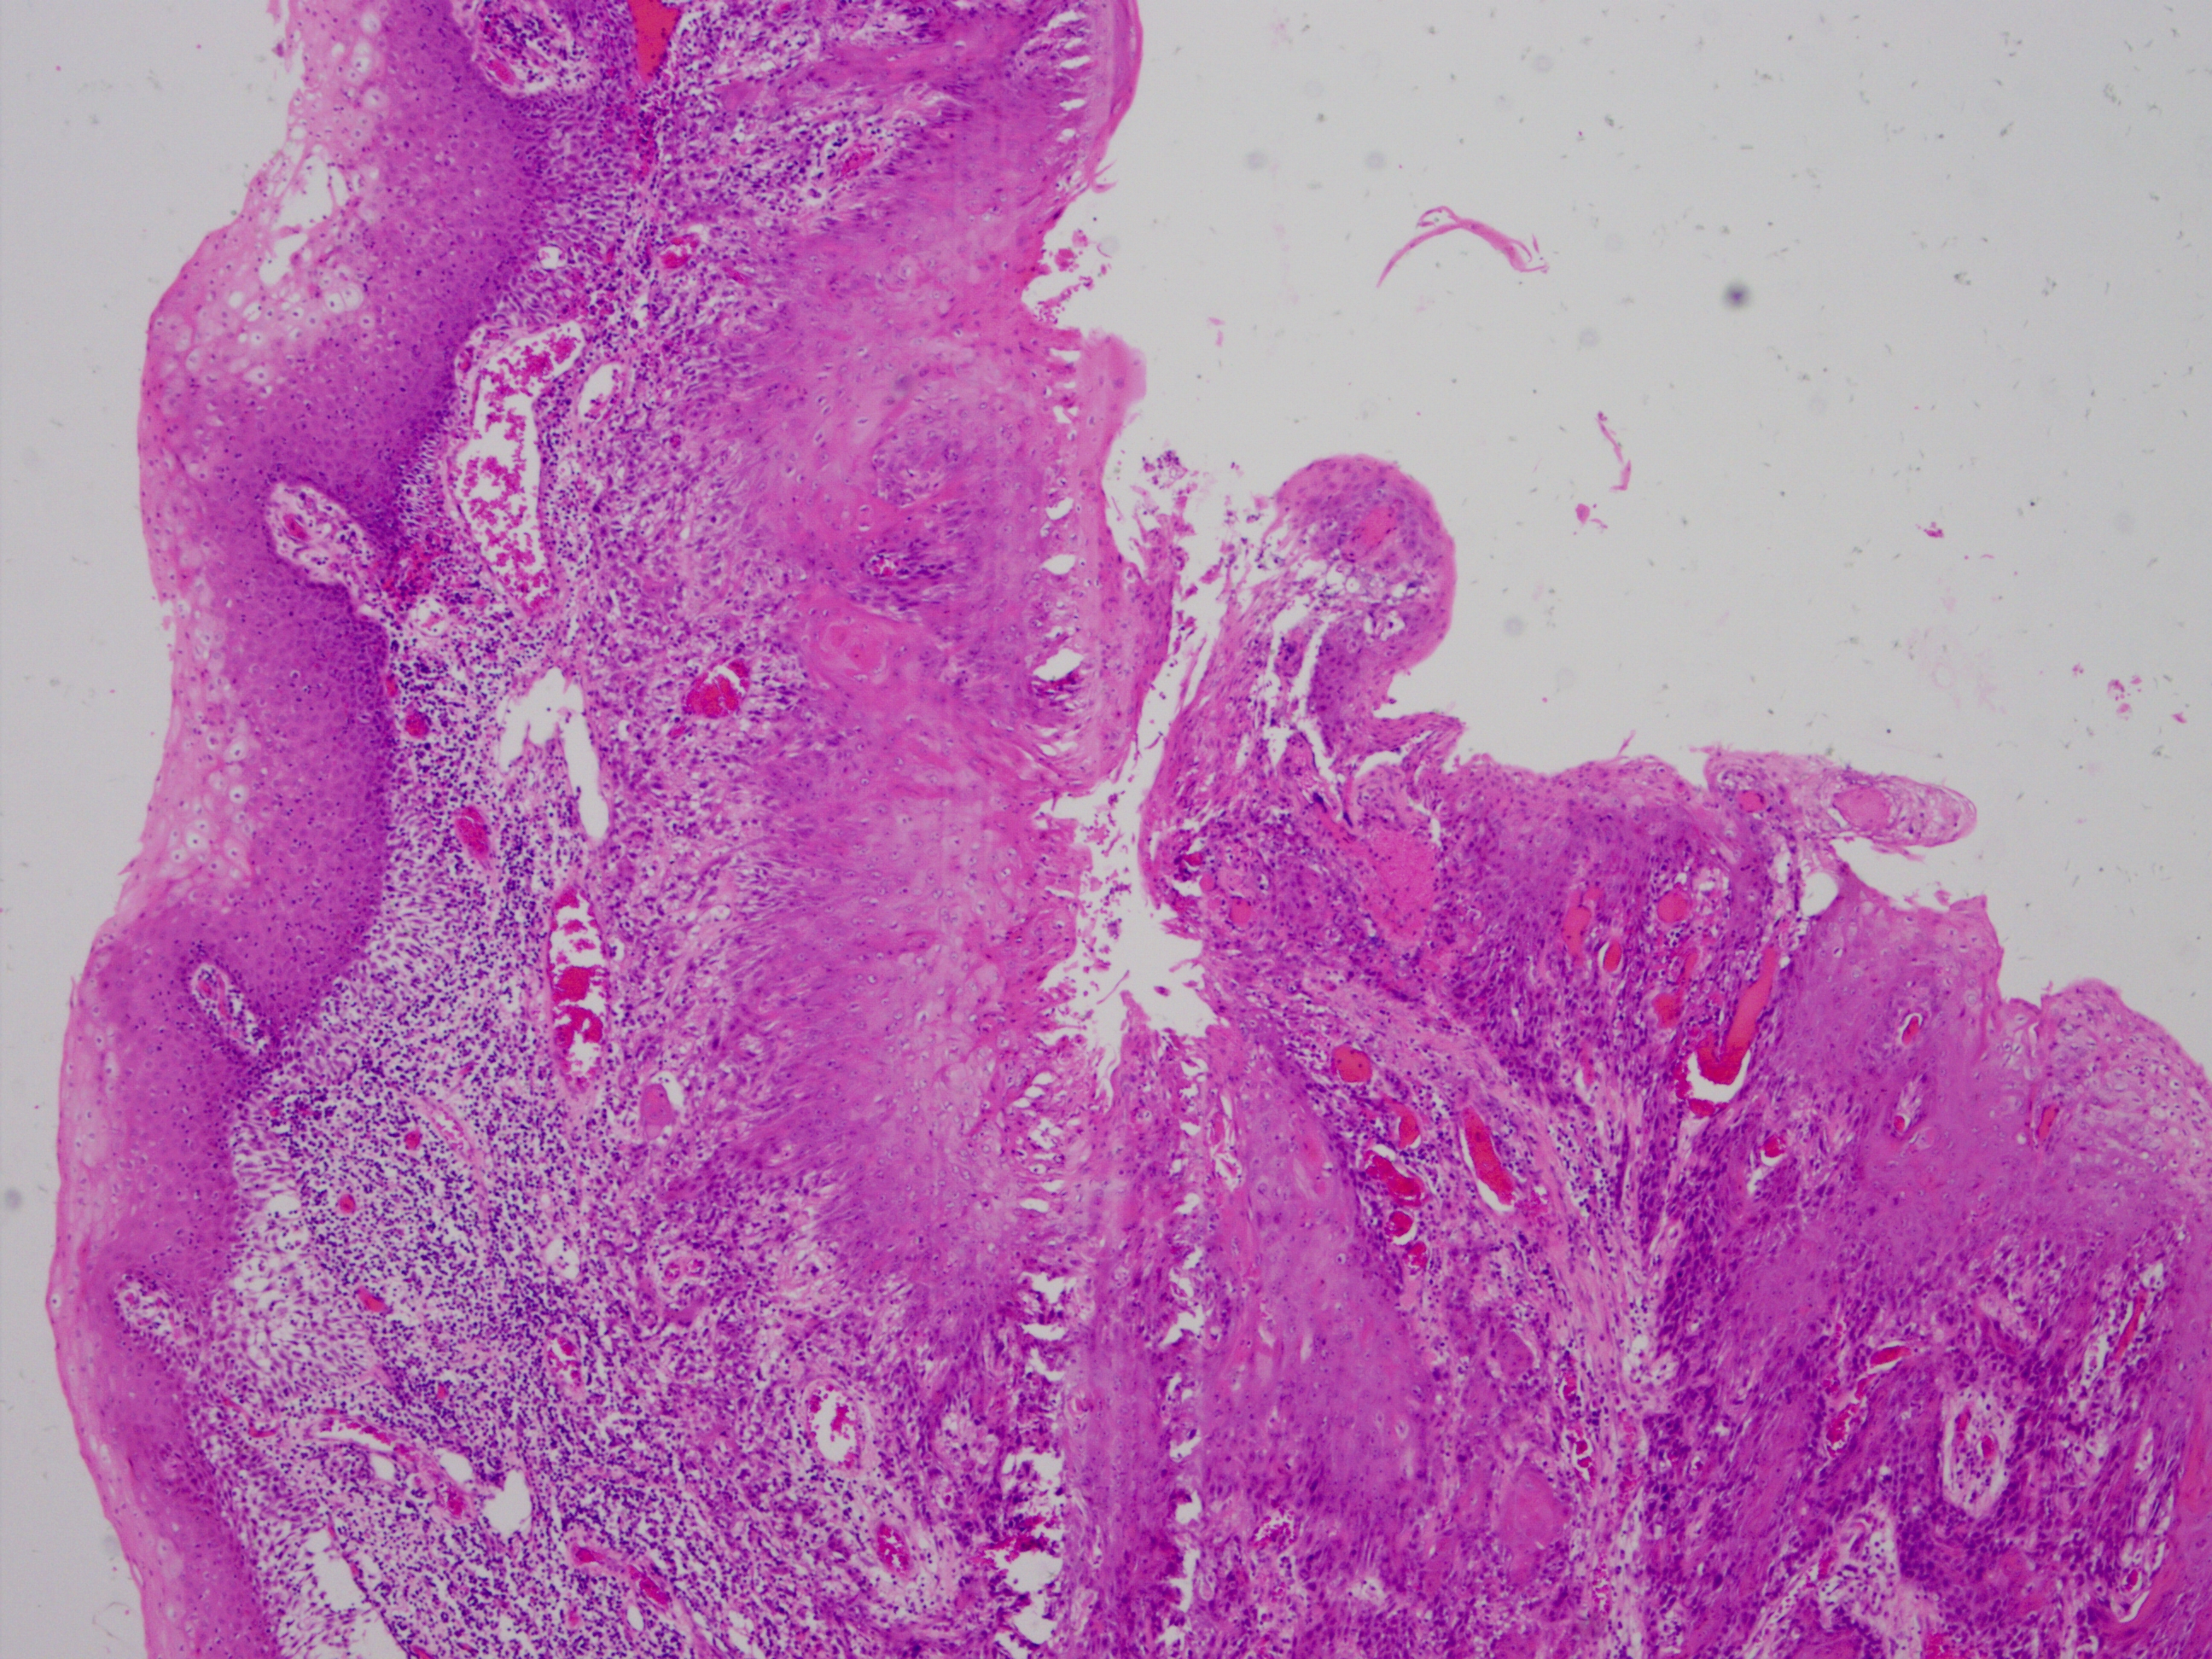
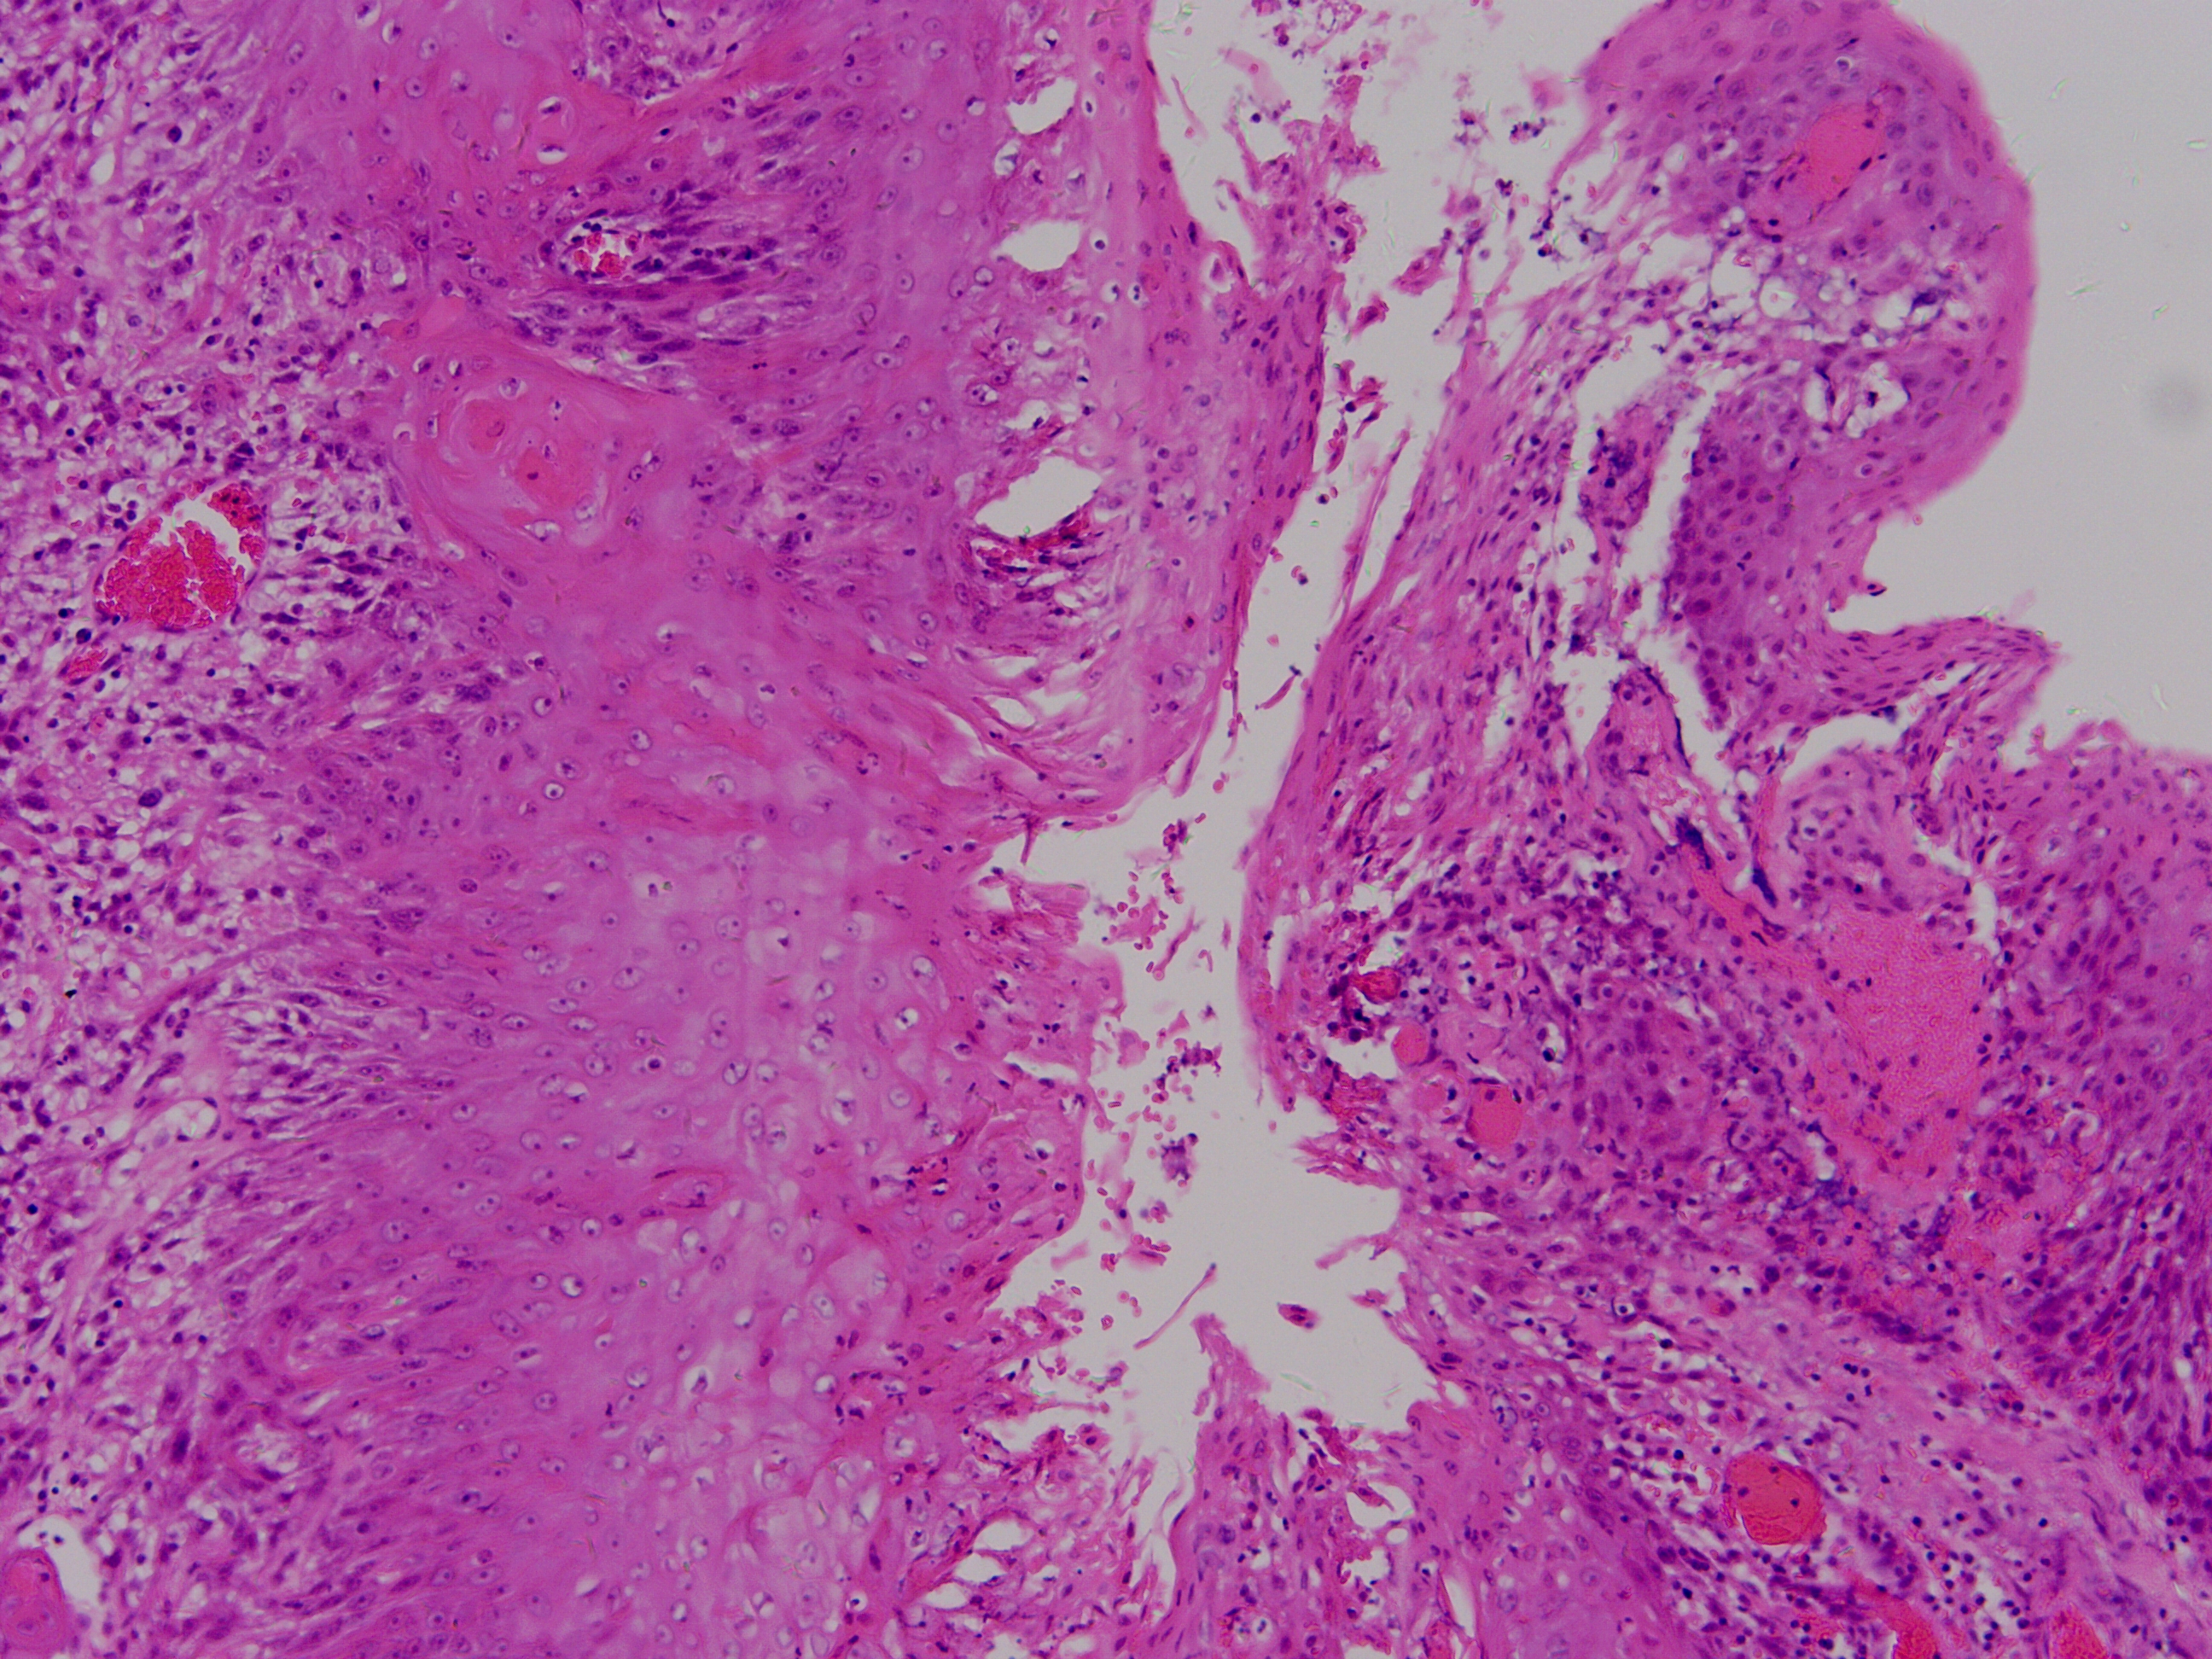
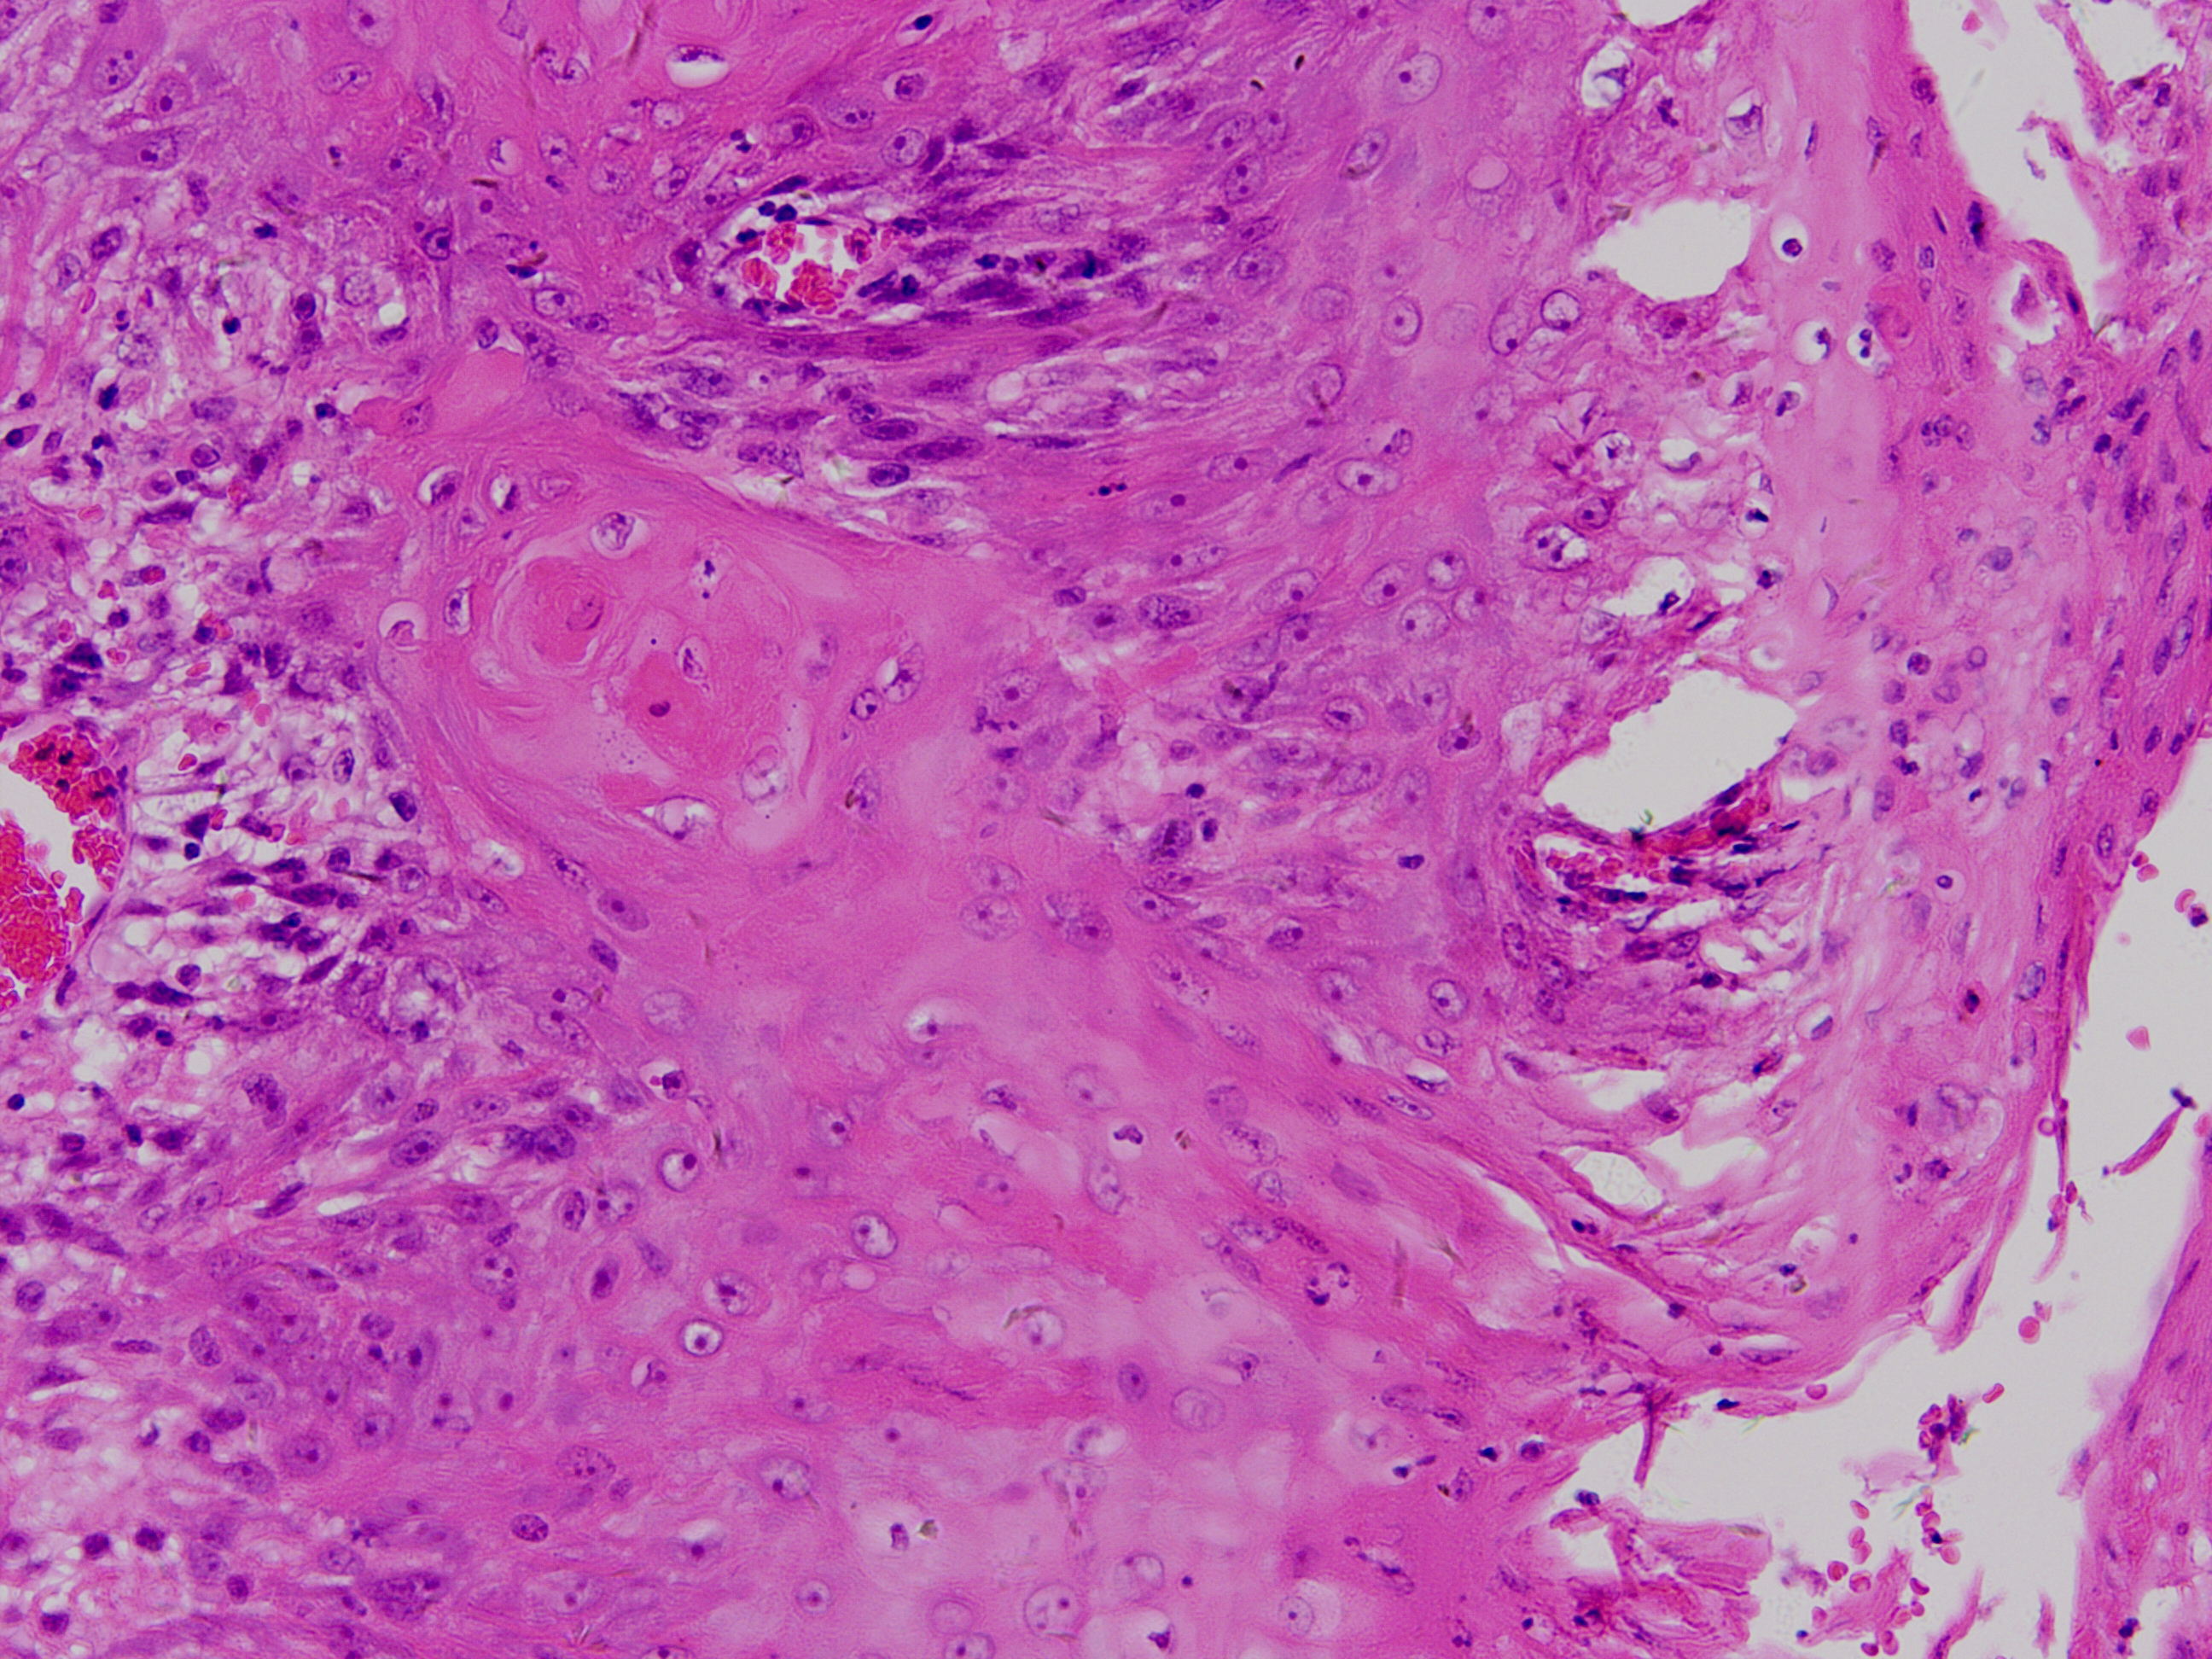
H&E-stained tissue from a patient who had surgery for a lesion of the buccal mucosa. The photos show the tumor using 4x, 10x and 20x objectives, in that order.
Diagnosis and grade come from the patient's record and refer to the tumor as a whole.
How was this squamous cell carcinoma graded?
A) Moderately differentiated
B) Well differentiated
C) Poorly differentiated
Well differentiated (option B).